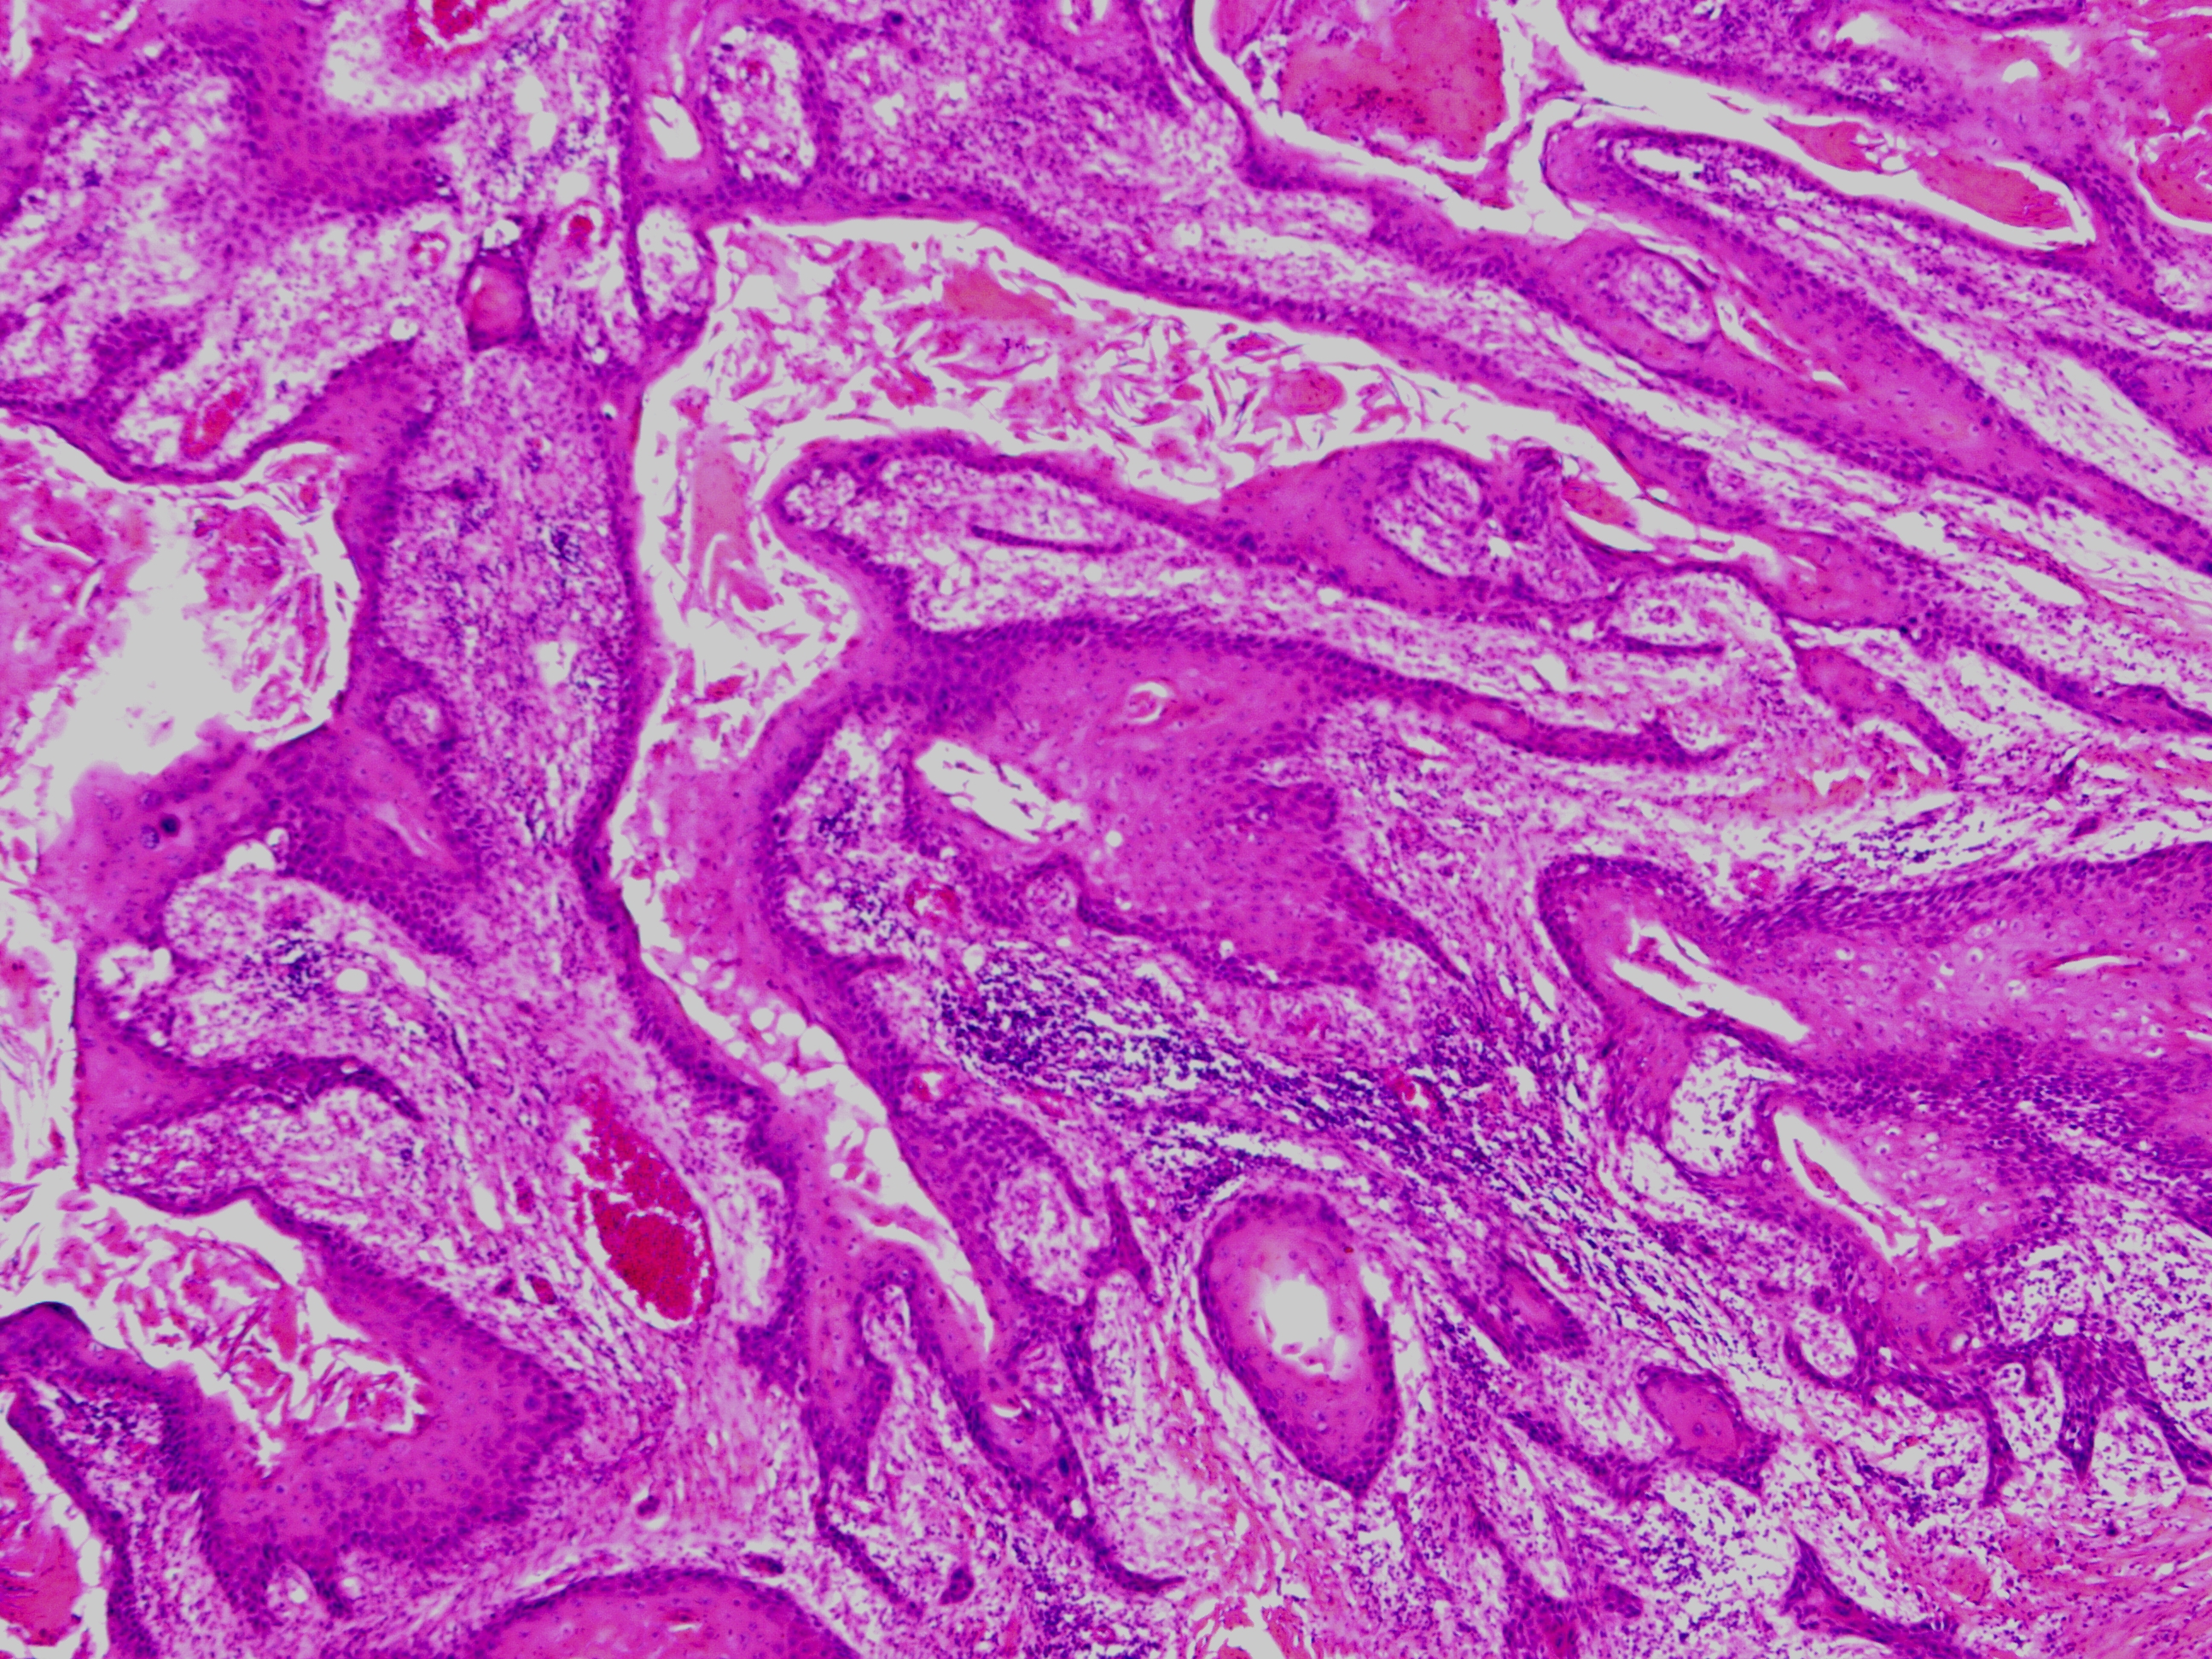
Figure 1. H&E, 4× objective.
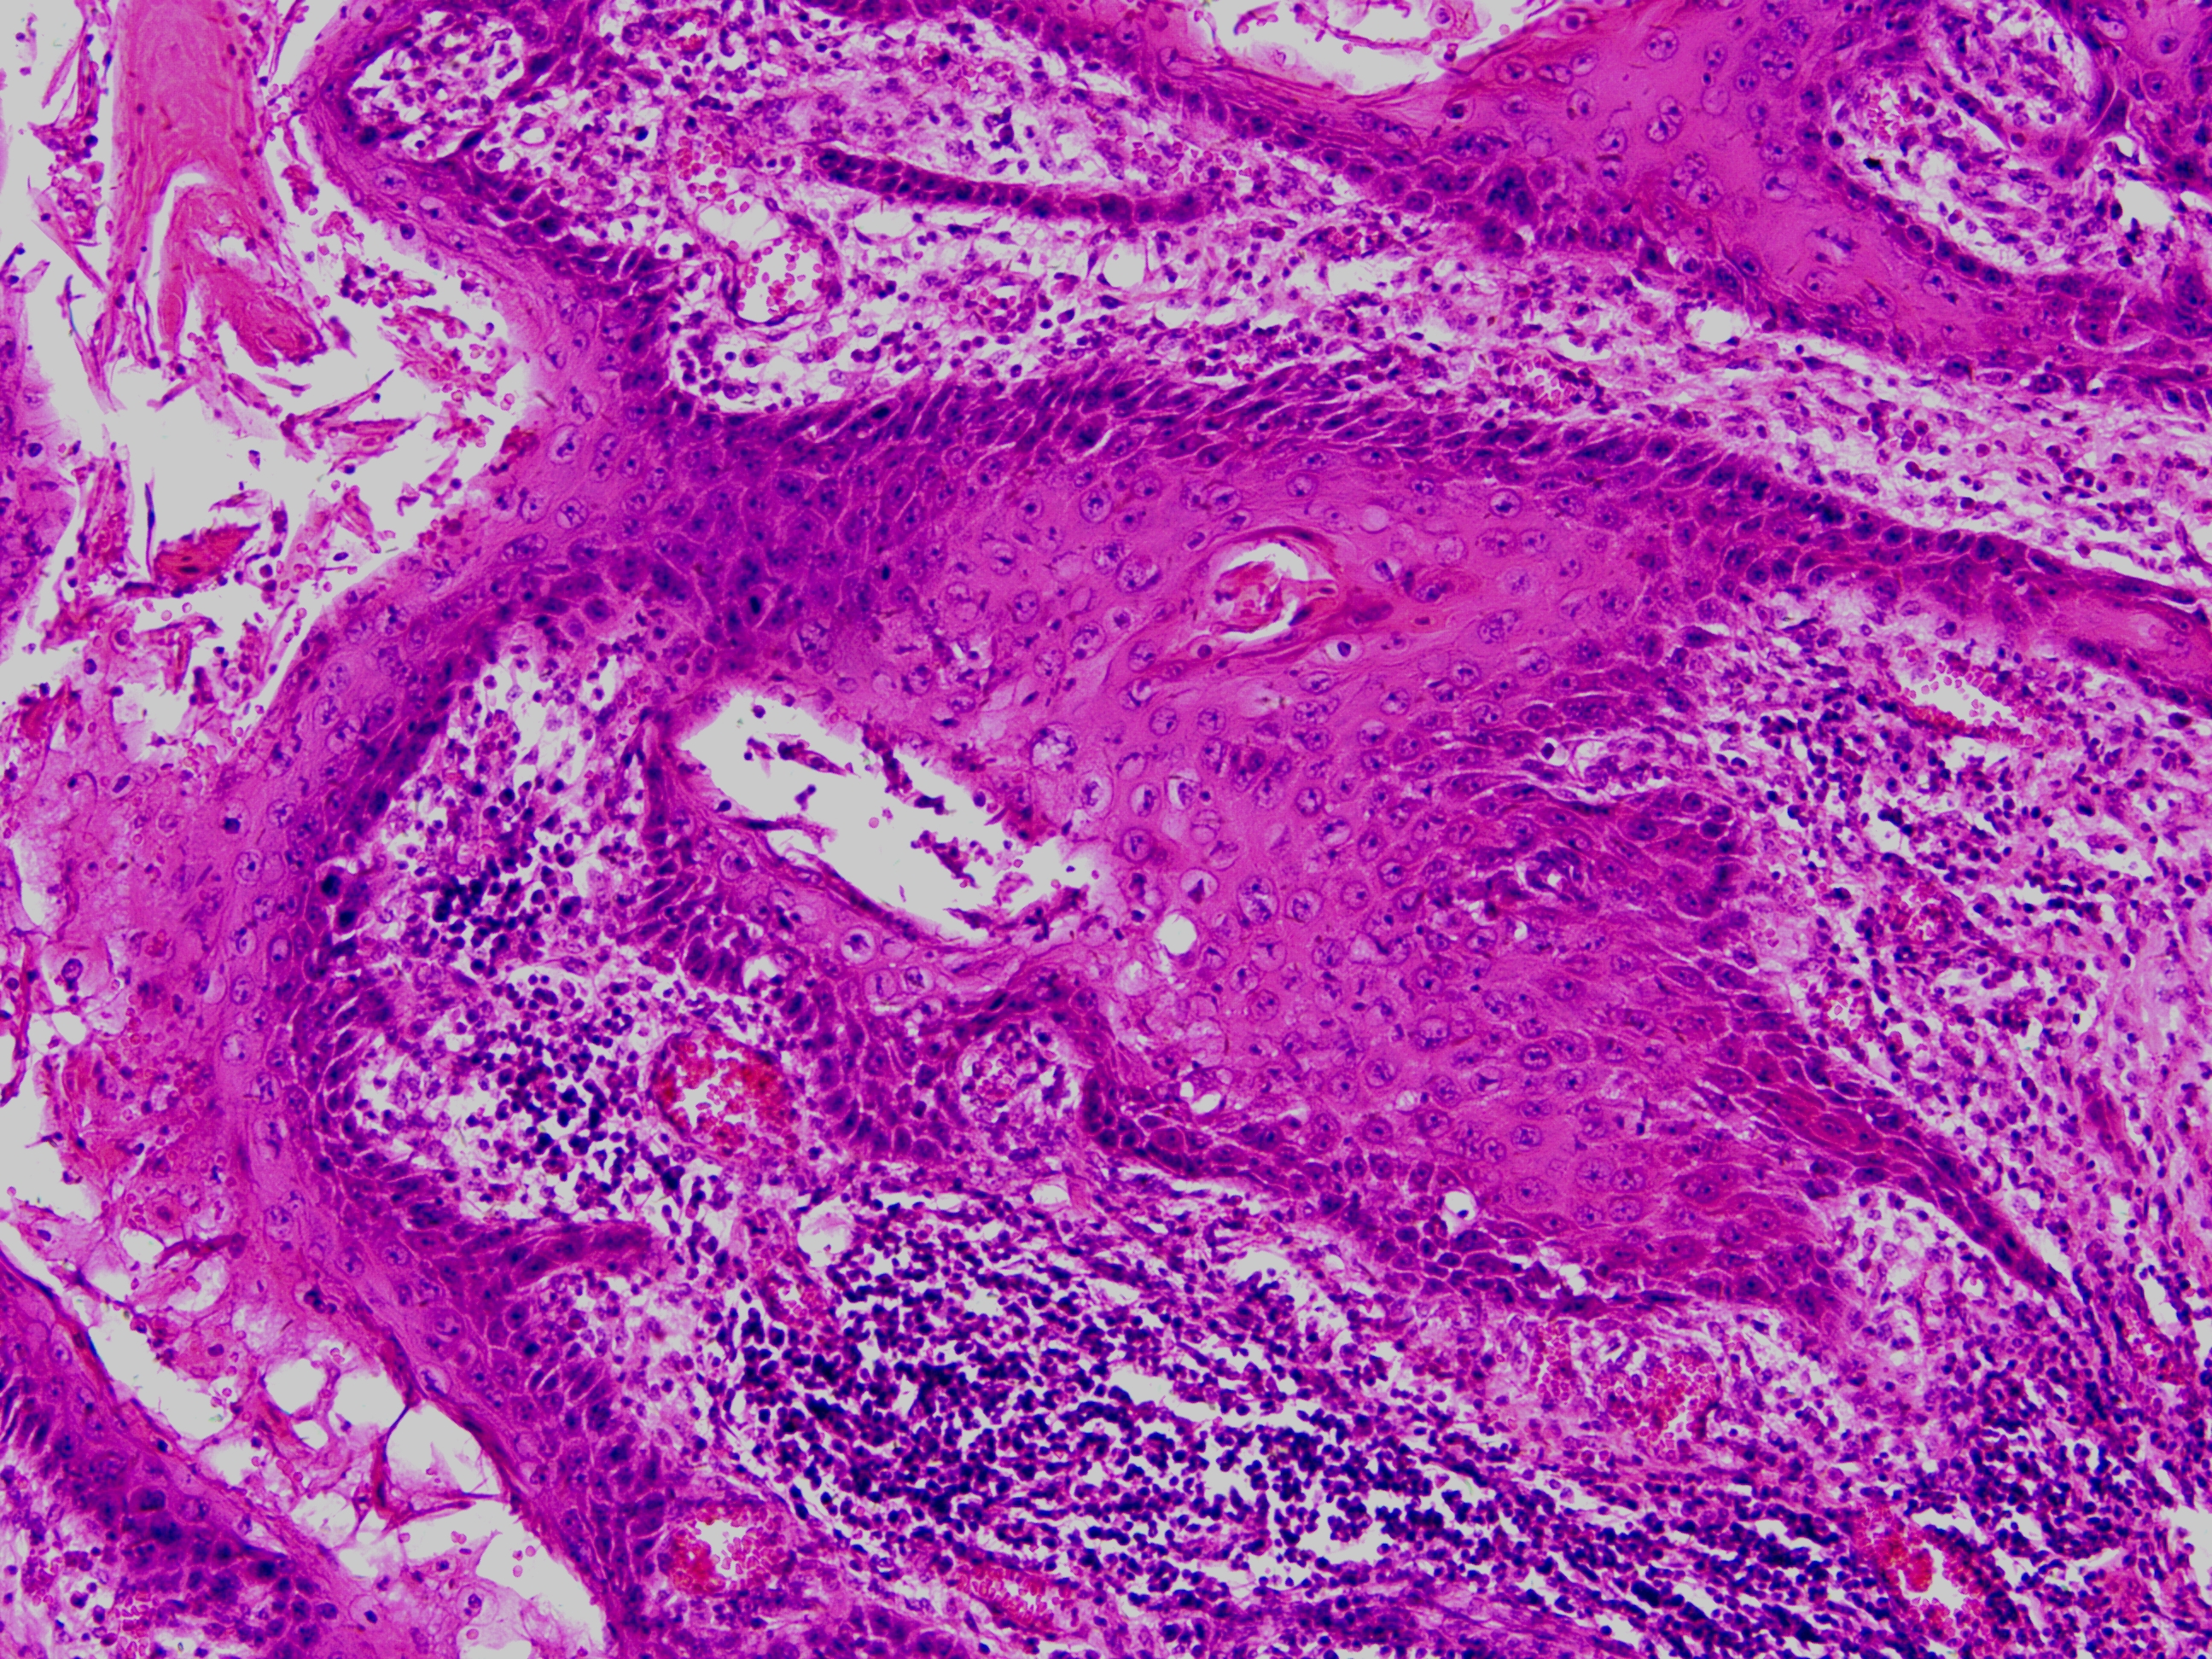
Figure 2. H&E, 10× objective.
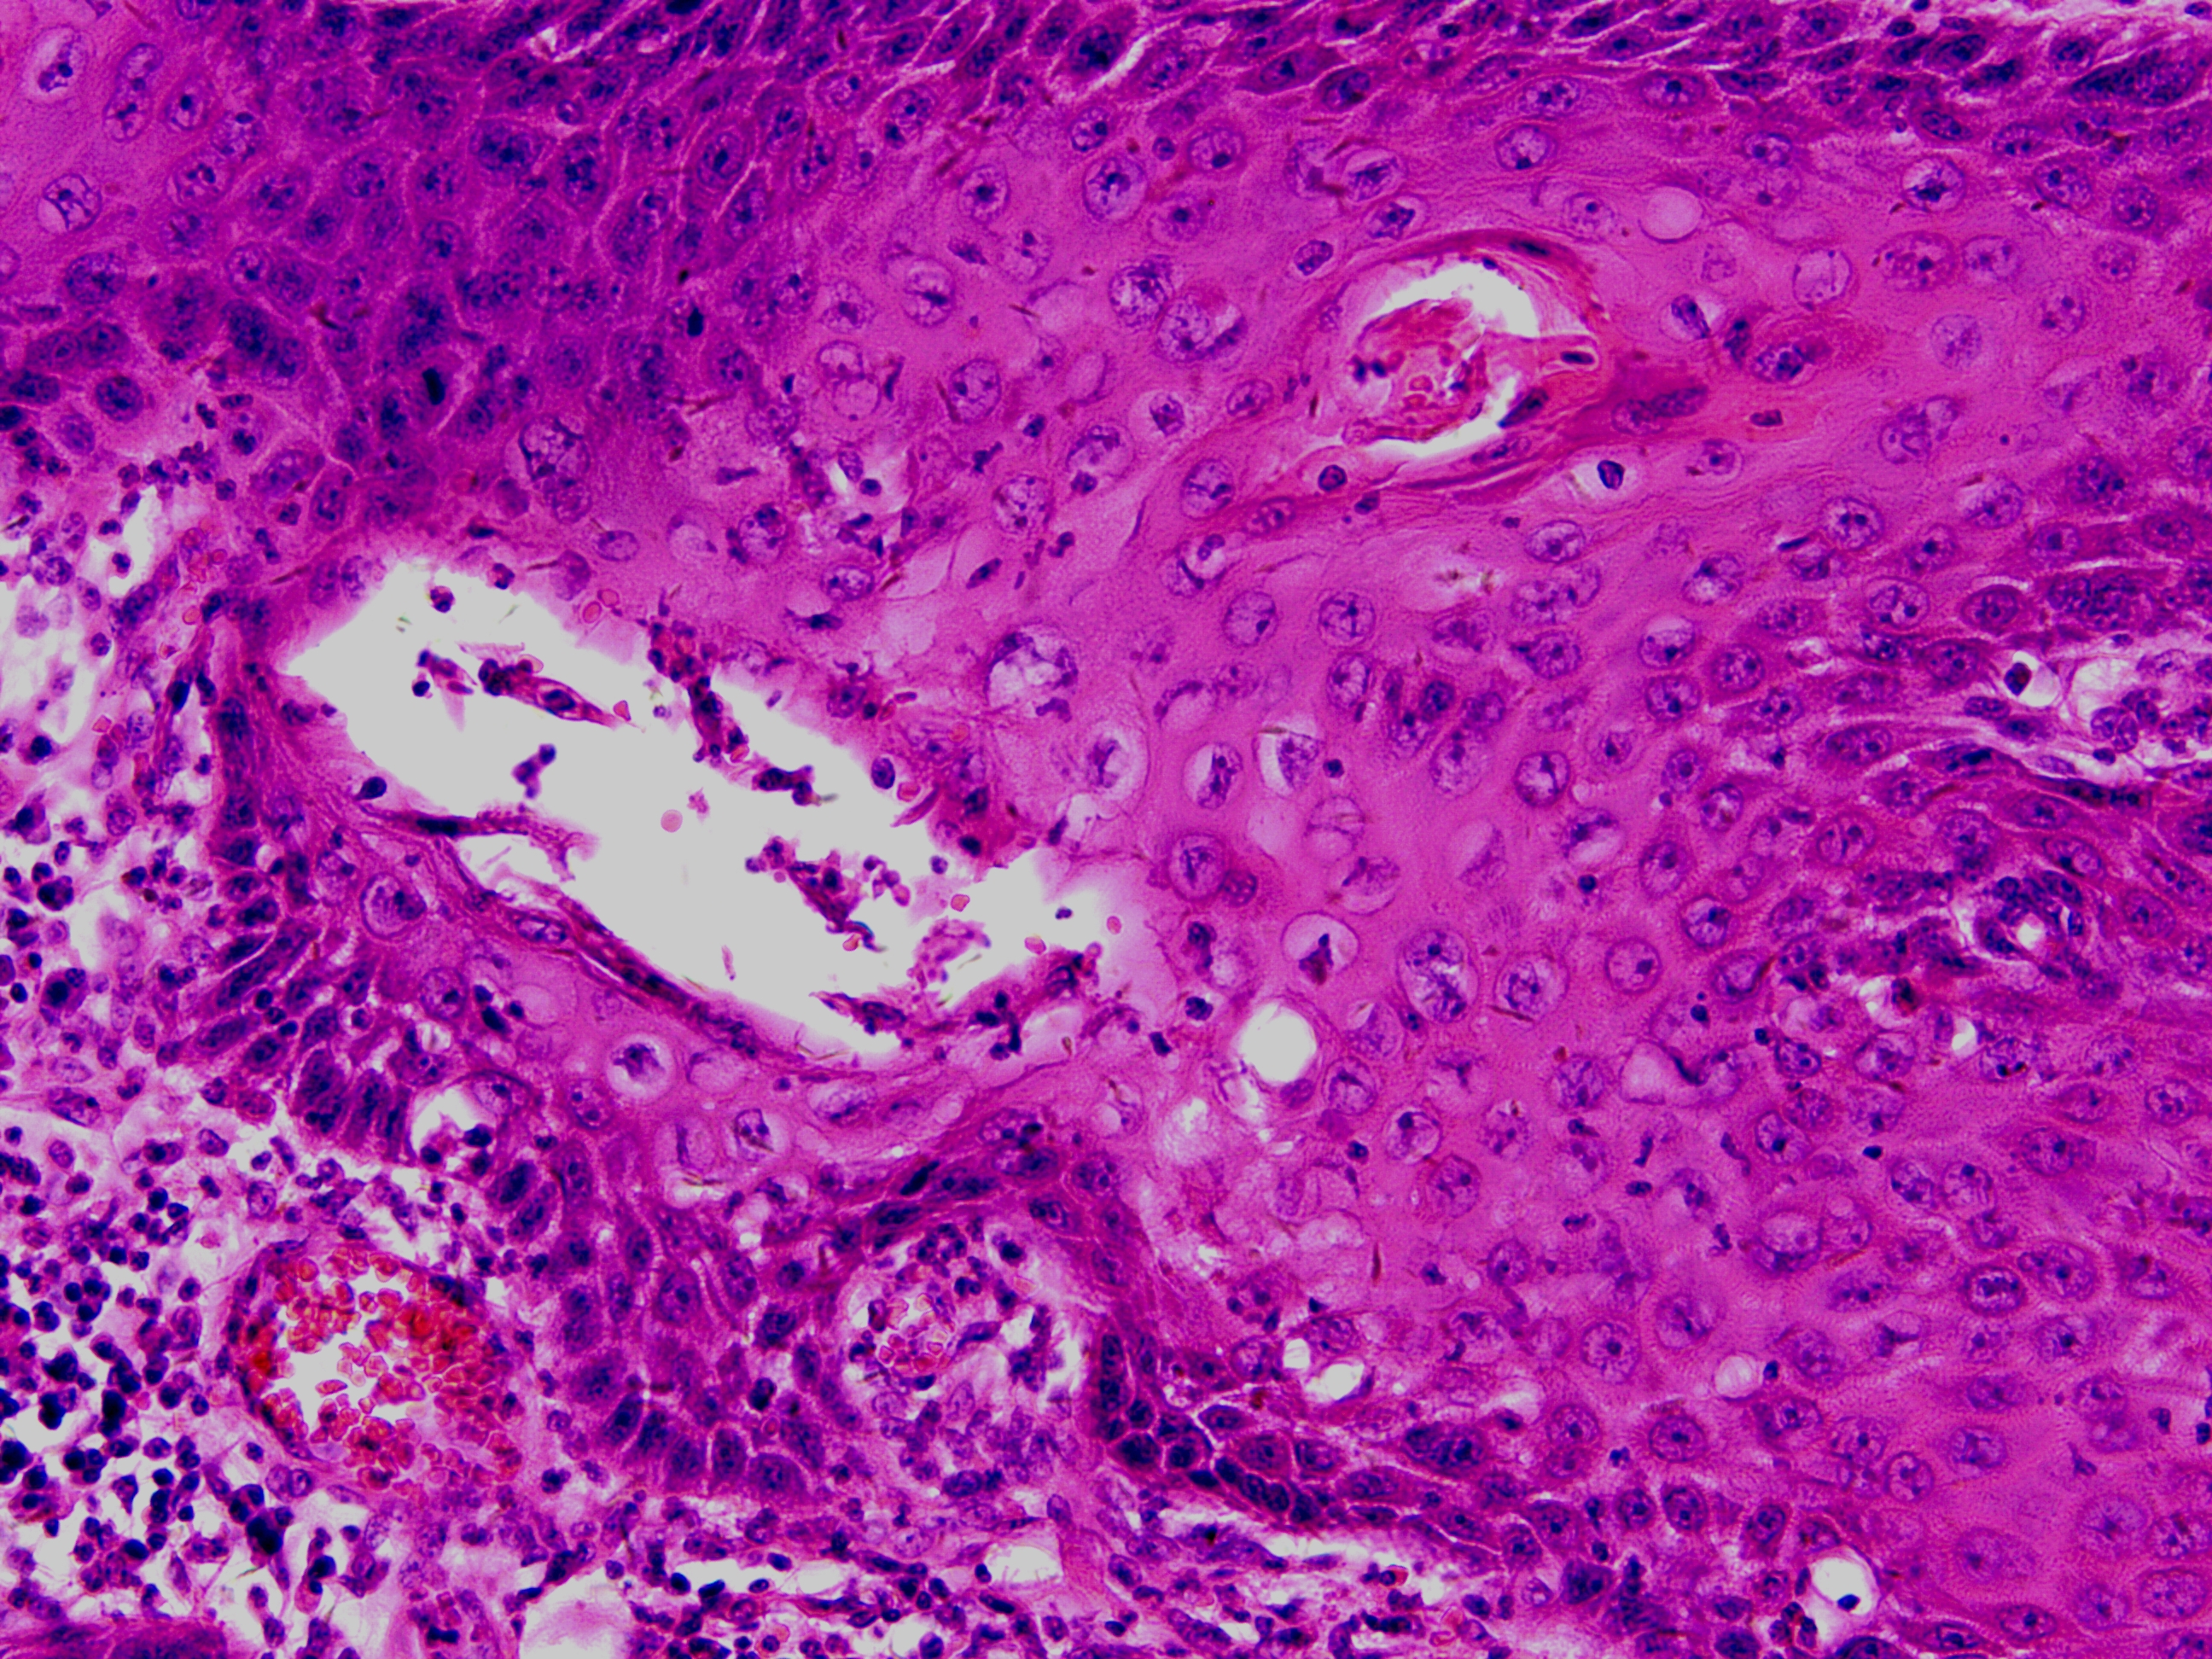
Figure 3. H&E, 20× objective.
Hematoxylin and eosin section from the gingiva or jaw, with the tumor core photographed through the microscope.
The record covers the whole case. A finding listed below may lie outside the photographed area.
The tumor was diagnosed as well differentiated squamous cell carcinoma (G1). No evidence of vascular invasion, perineural invasion (PNI) or metastasis to head and neck lymph nodes is recorded. The surgical margin was recorded as negative.